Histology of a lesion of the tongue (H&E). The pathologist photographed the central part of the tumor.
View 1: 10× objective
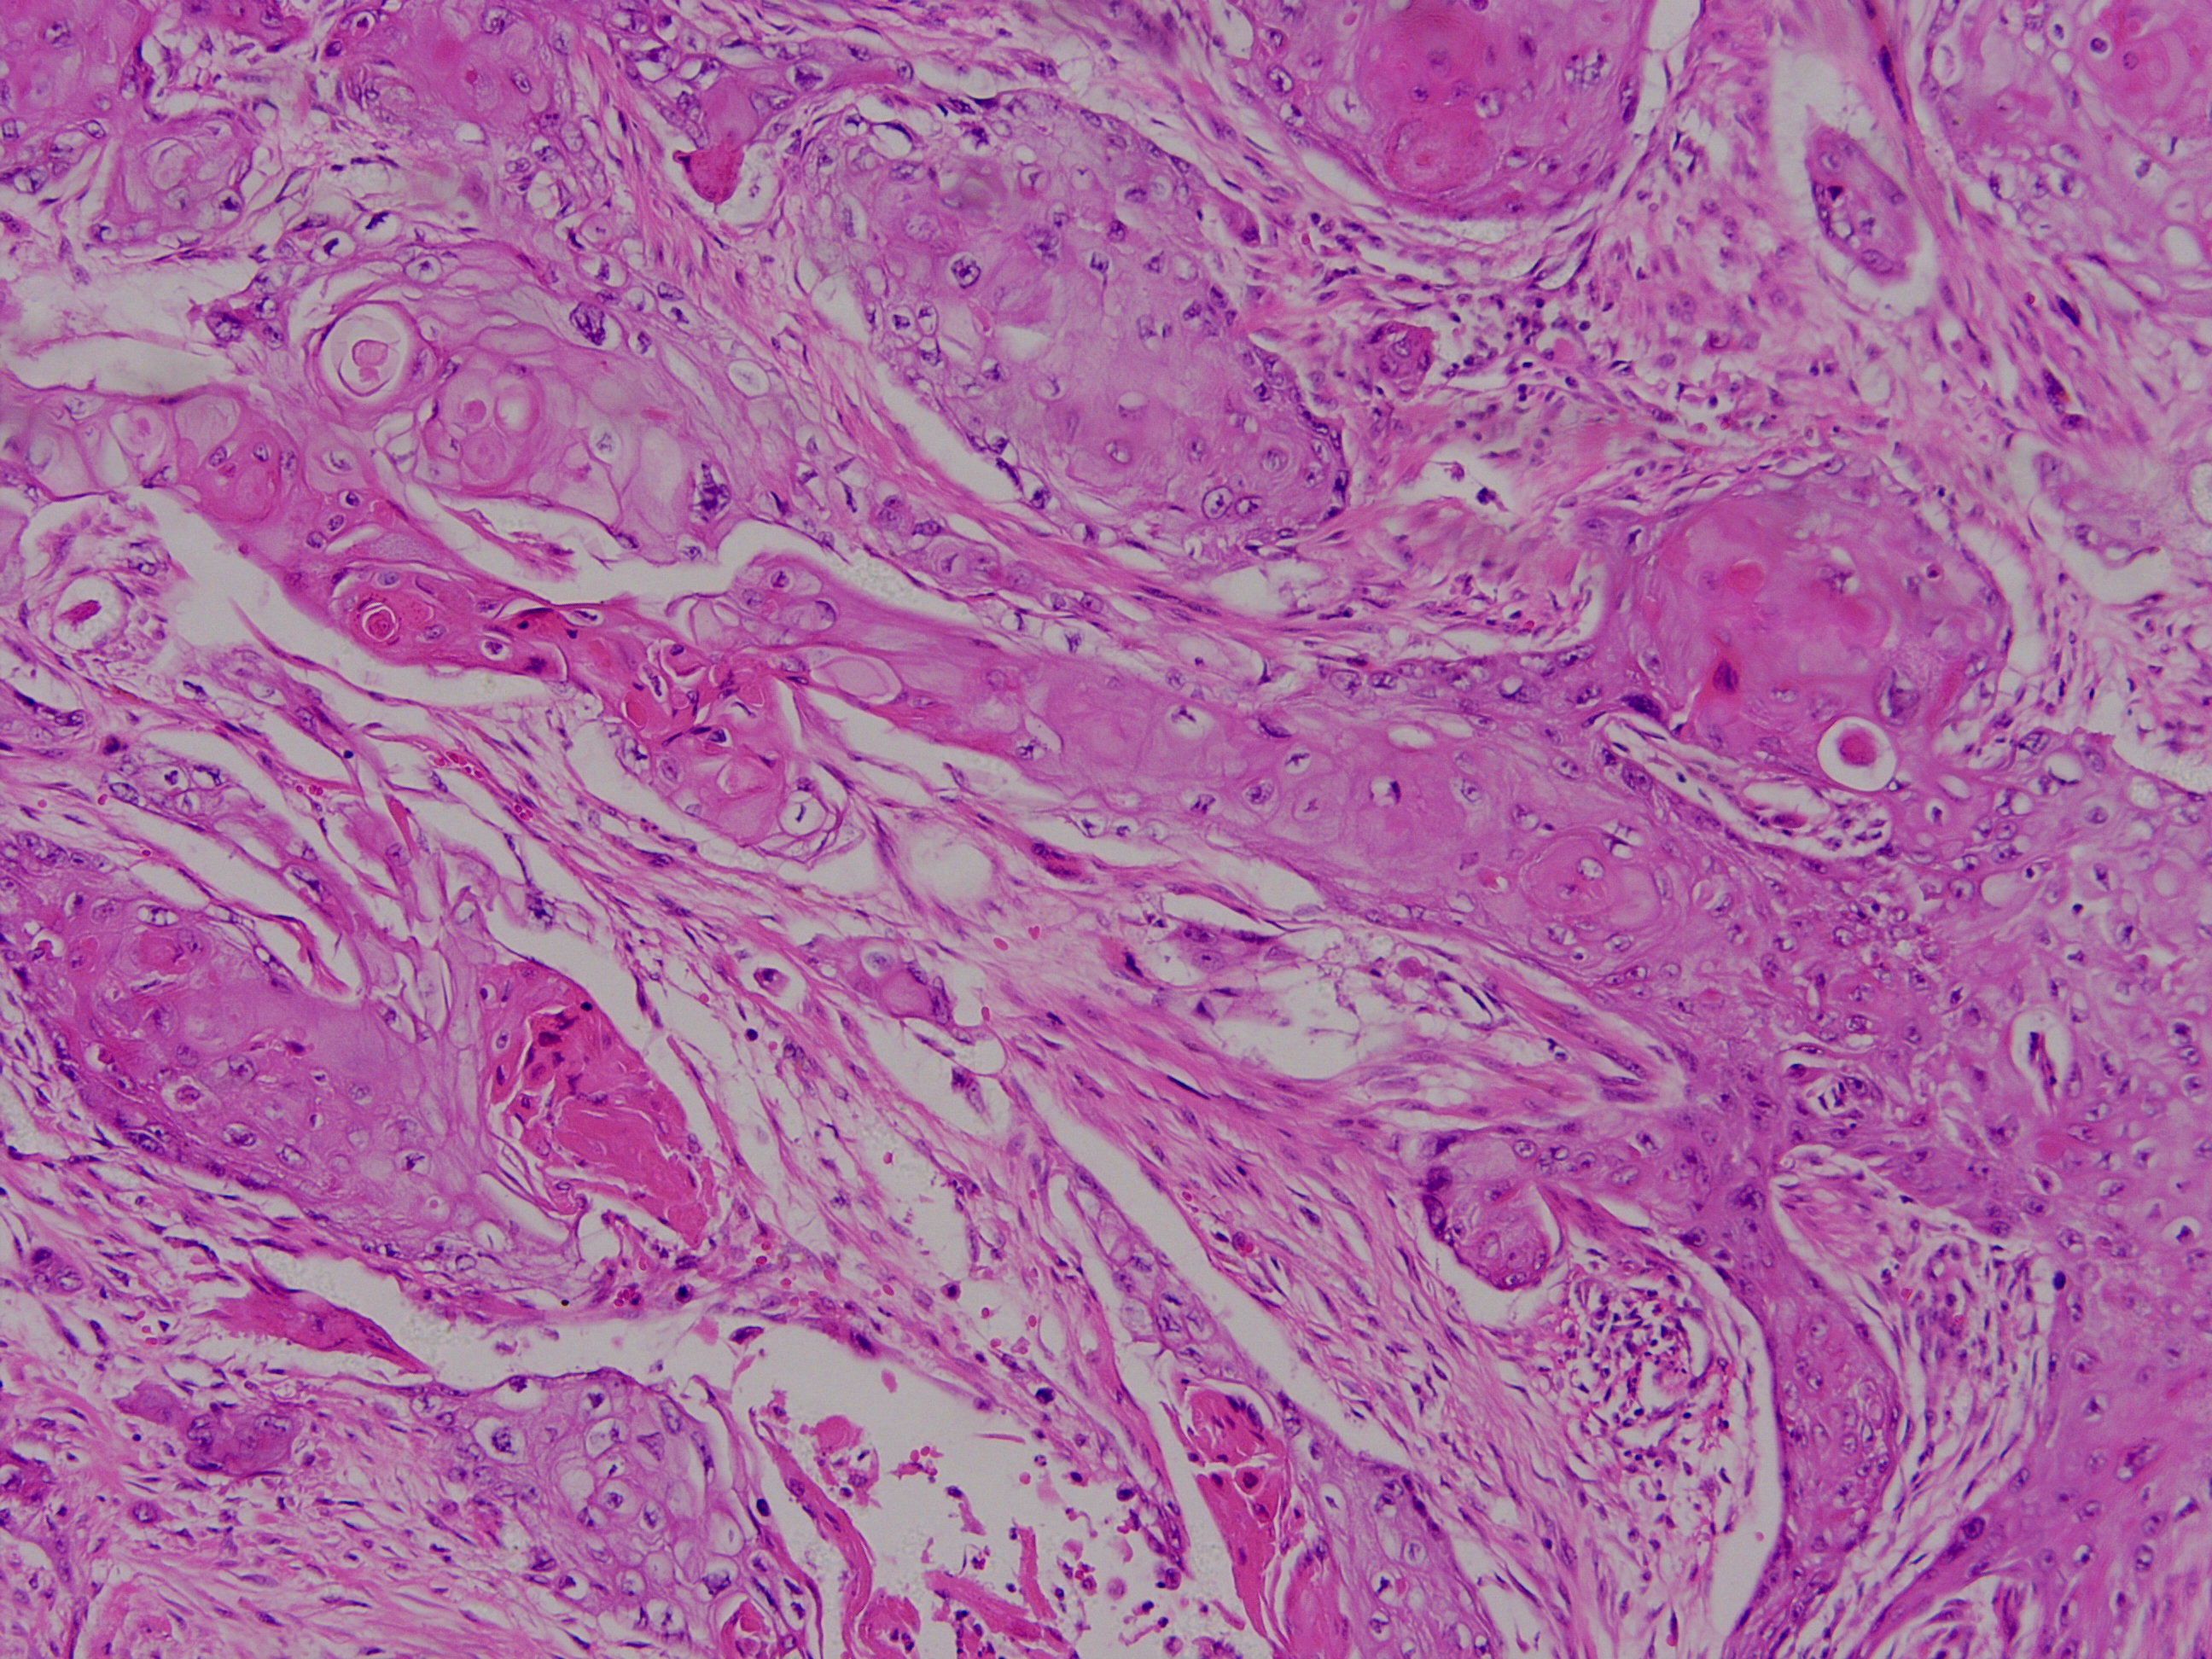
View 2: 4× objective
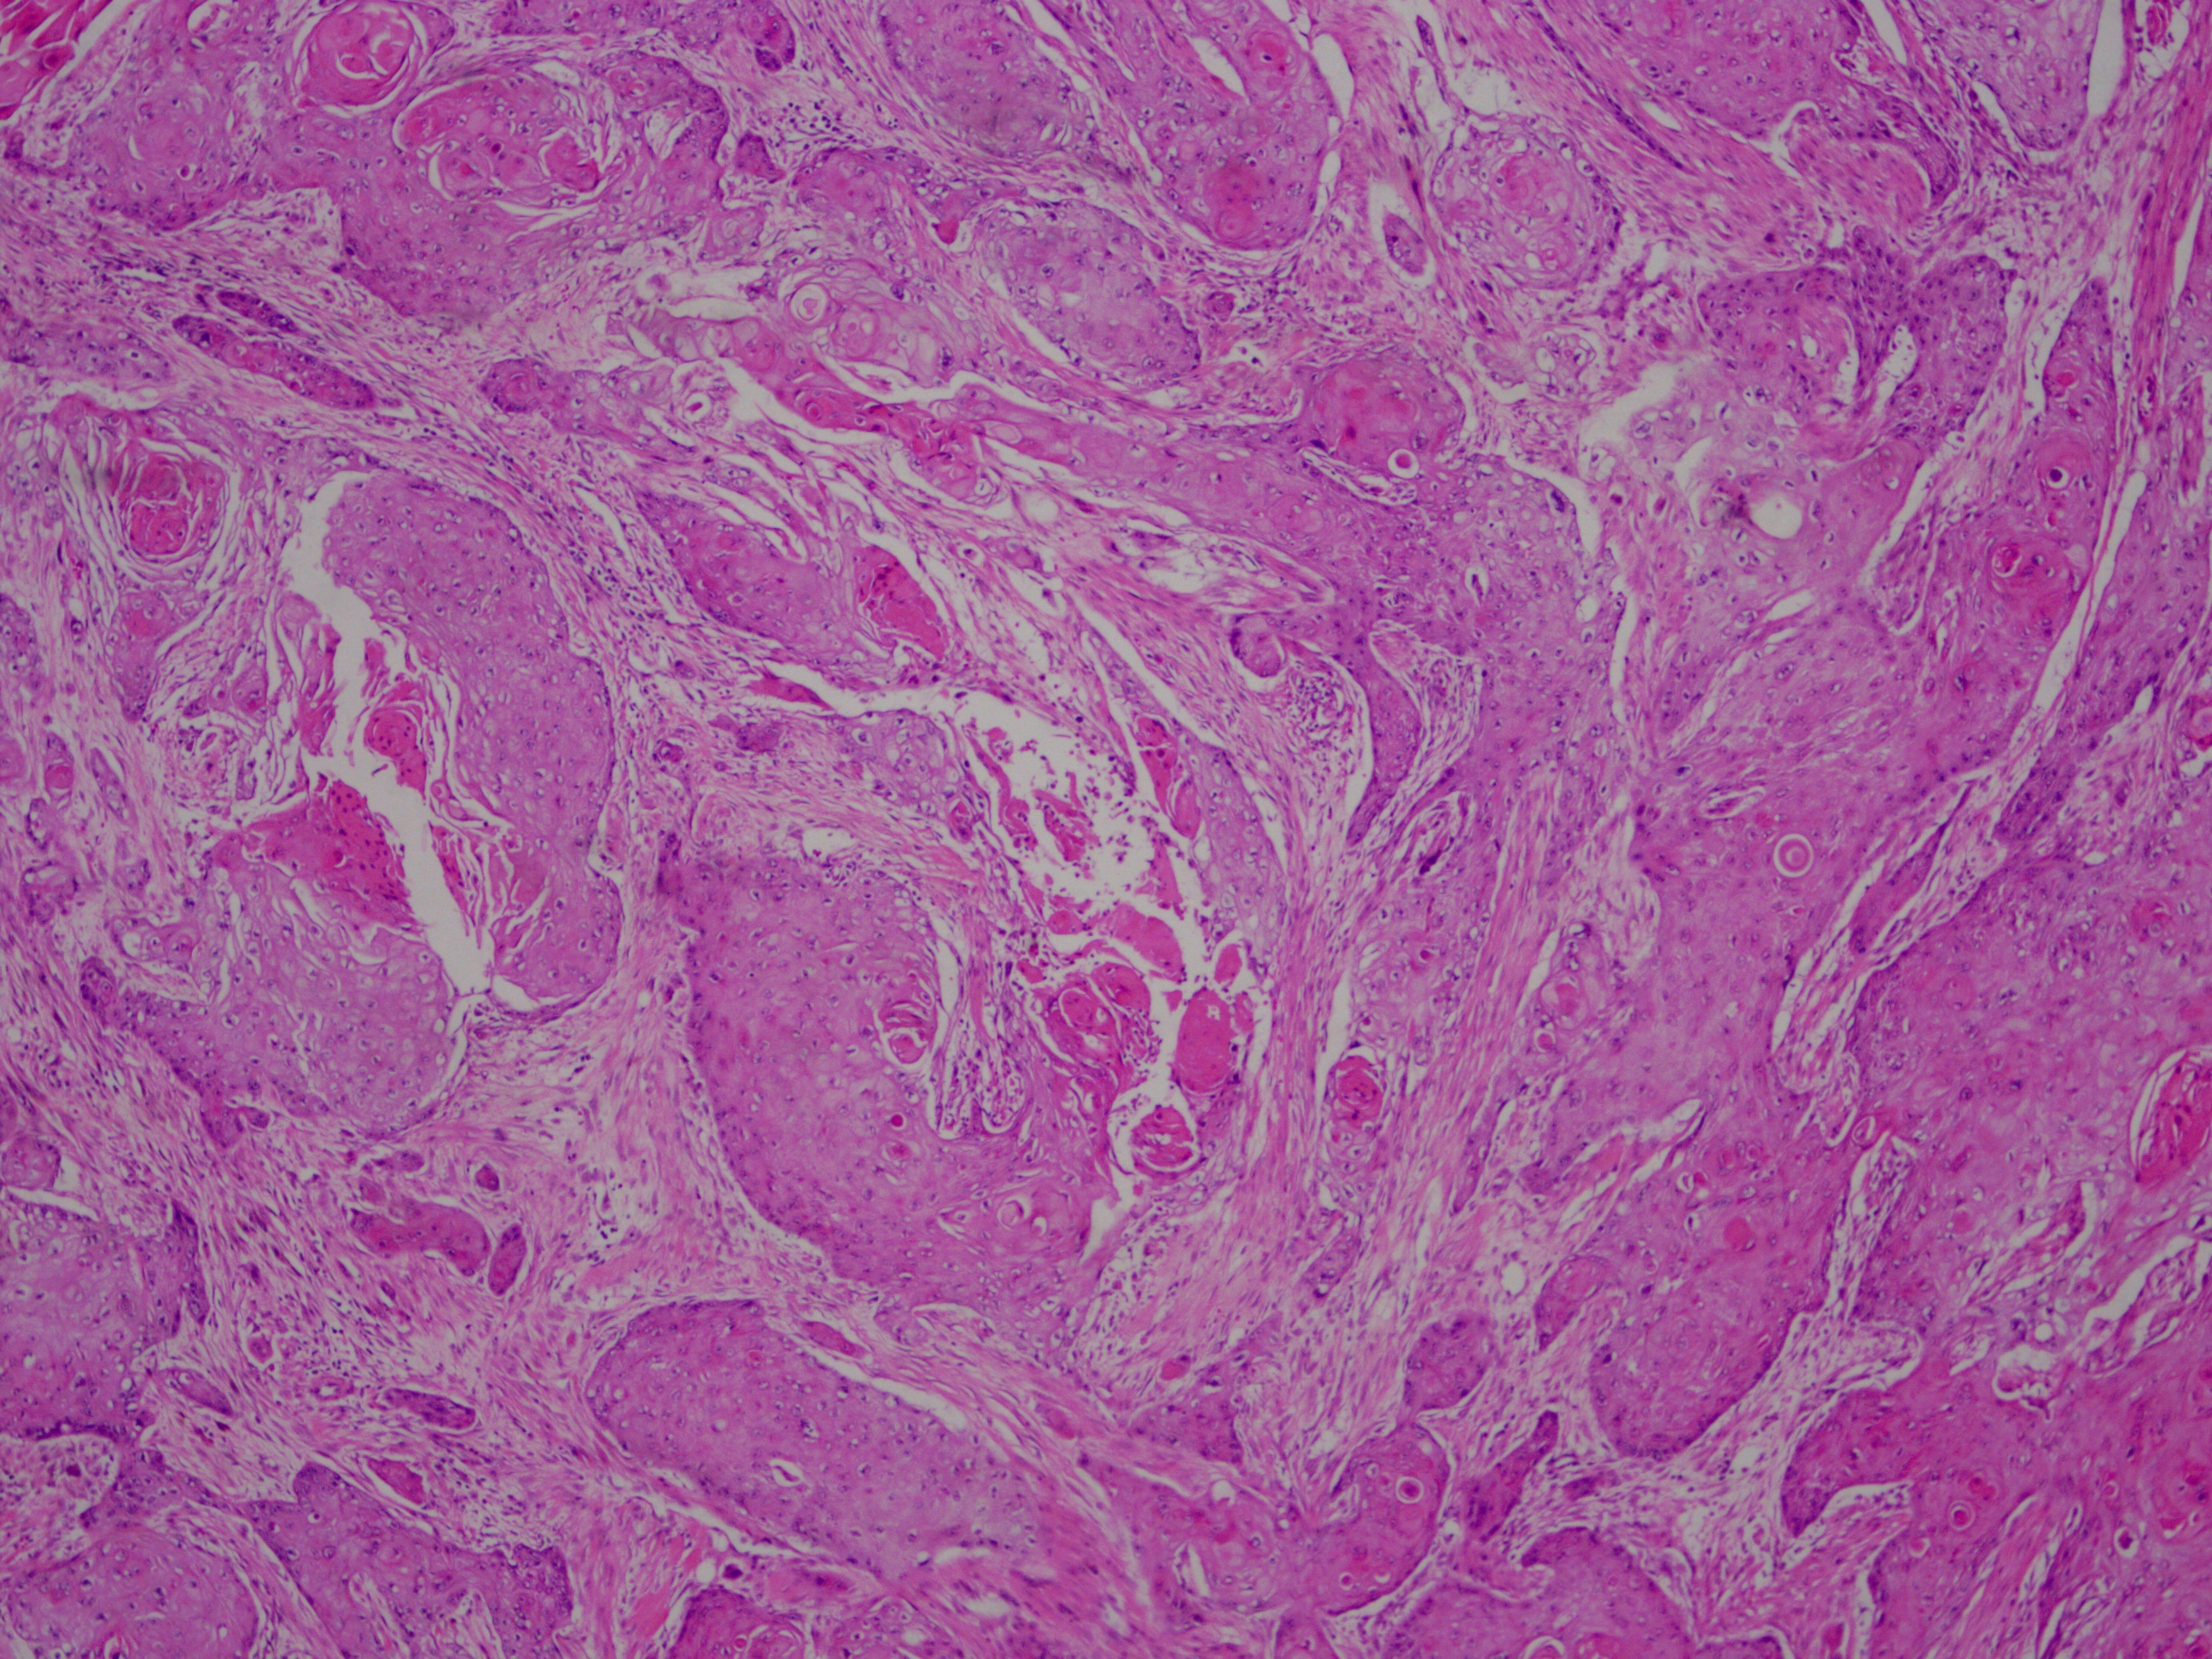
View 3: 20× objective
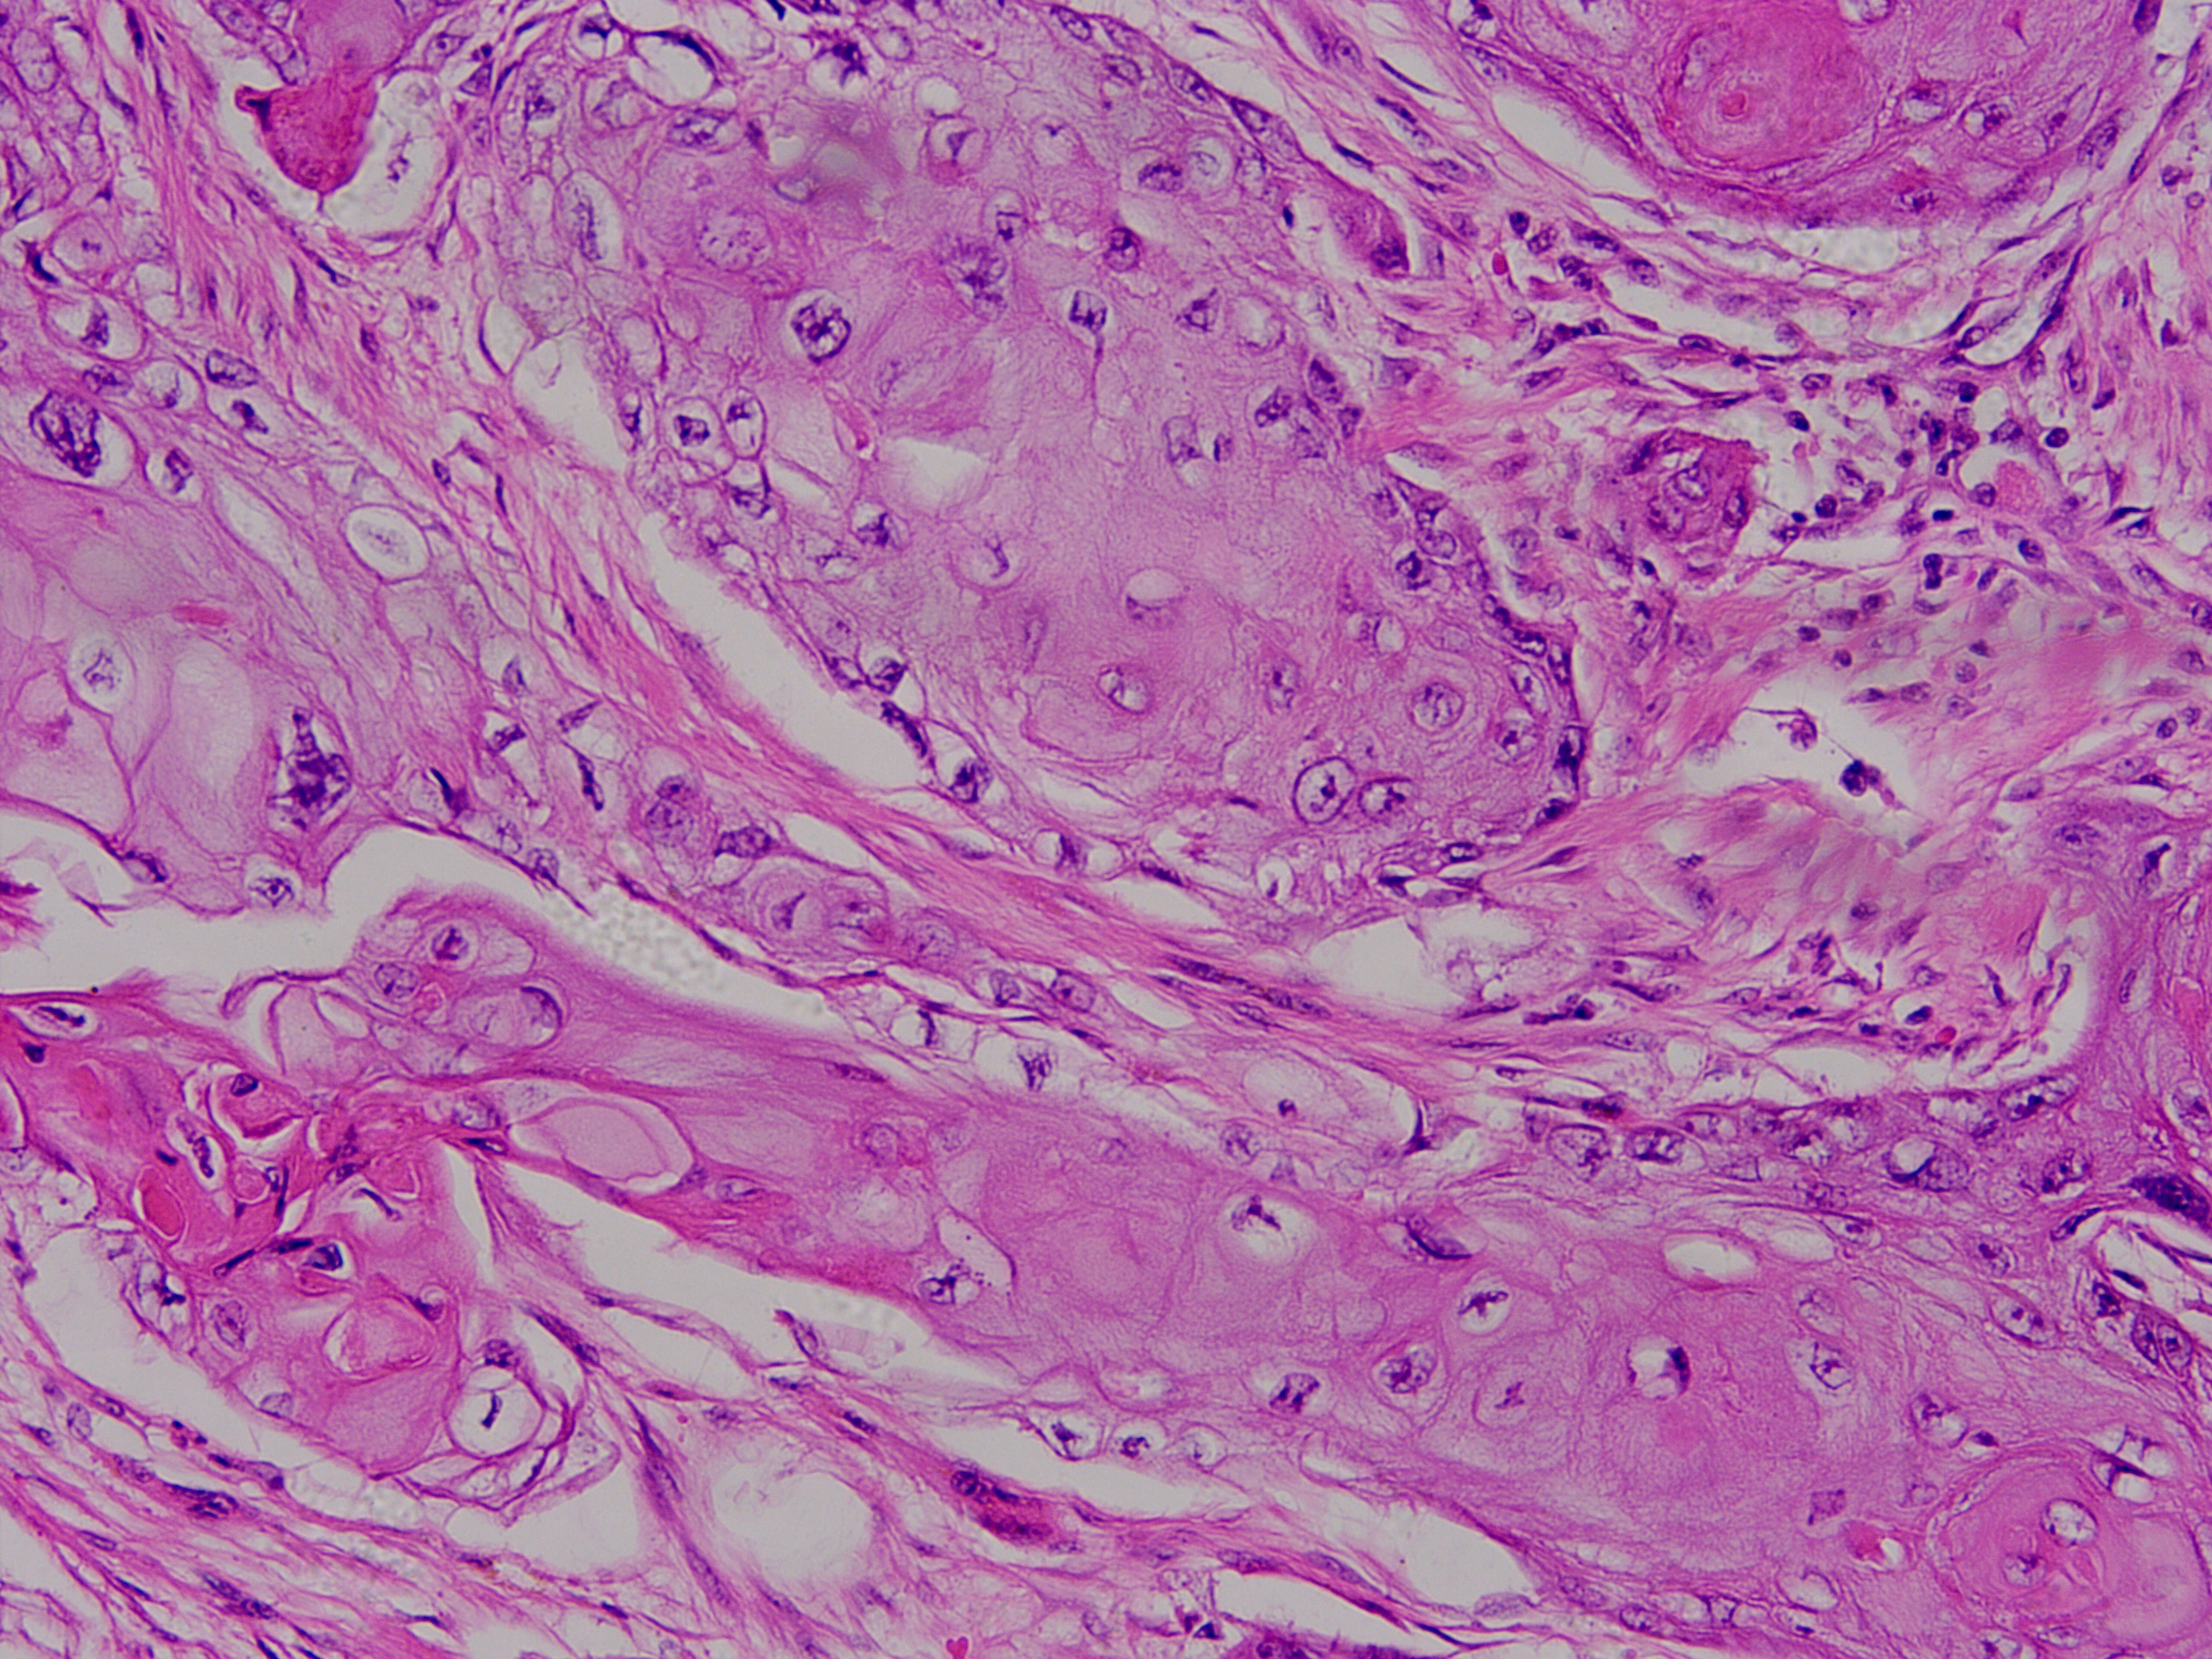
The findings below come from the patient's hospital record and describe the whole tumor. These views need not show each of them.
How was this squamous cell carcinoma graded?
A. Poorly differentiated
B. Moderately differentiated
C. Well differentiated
Answer: B. Moderately differentiated.
There is no record of perineural invasion (PNI), intravascular tumor emboli or metastasis to head and neck lymph nodes. The record gives the resection margin as negative.